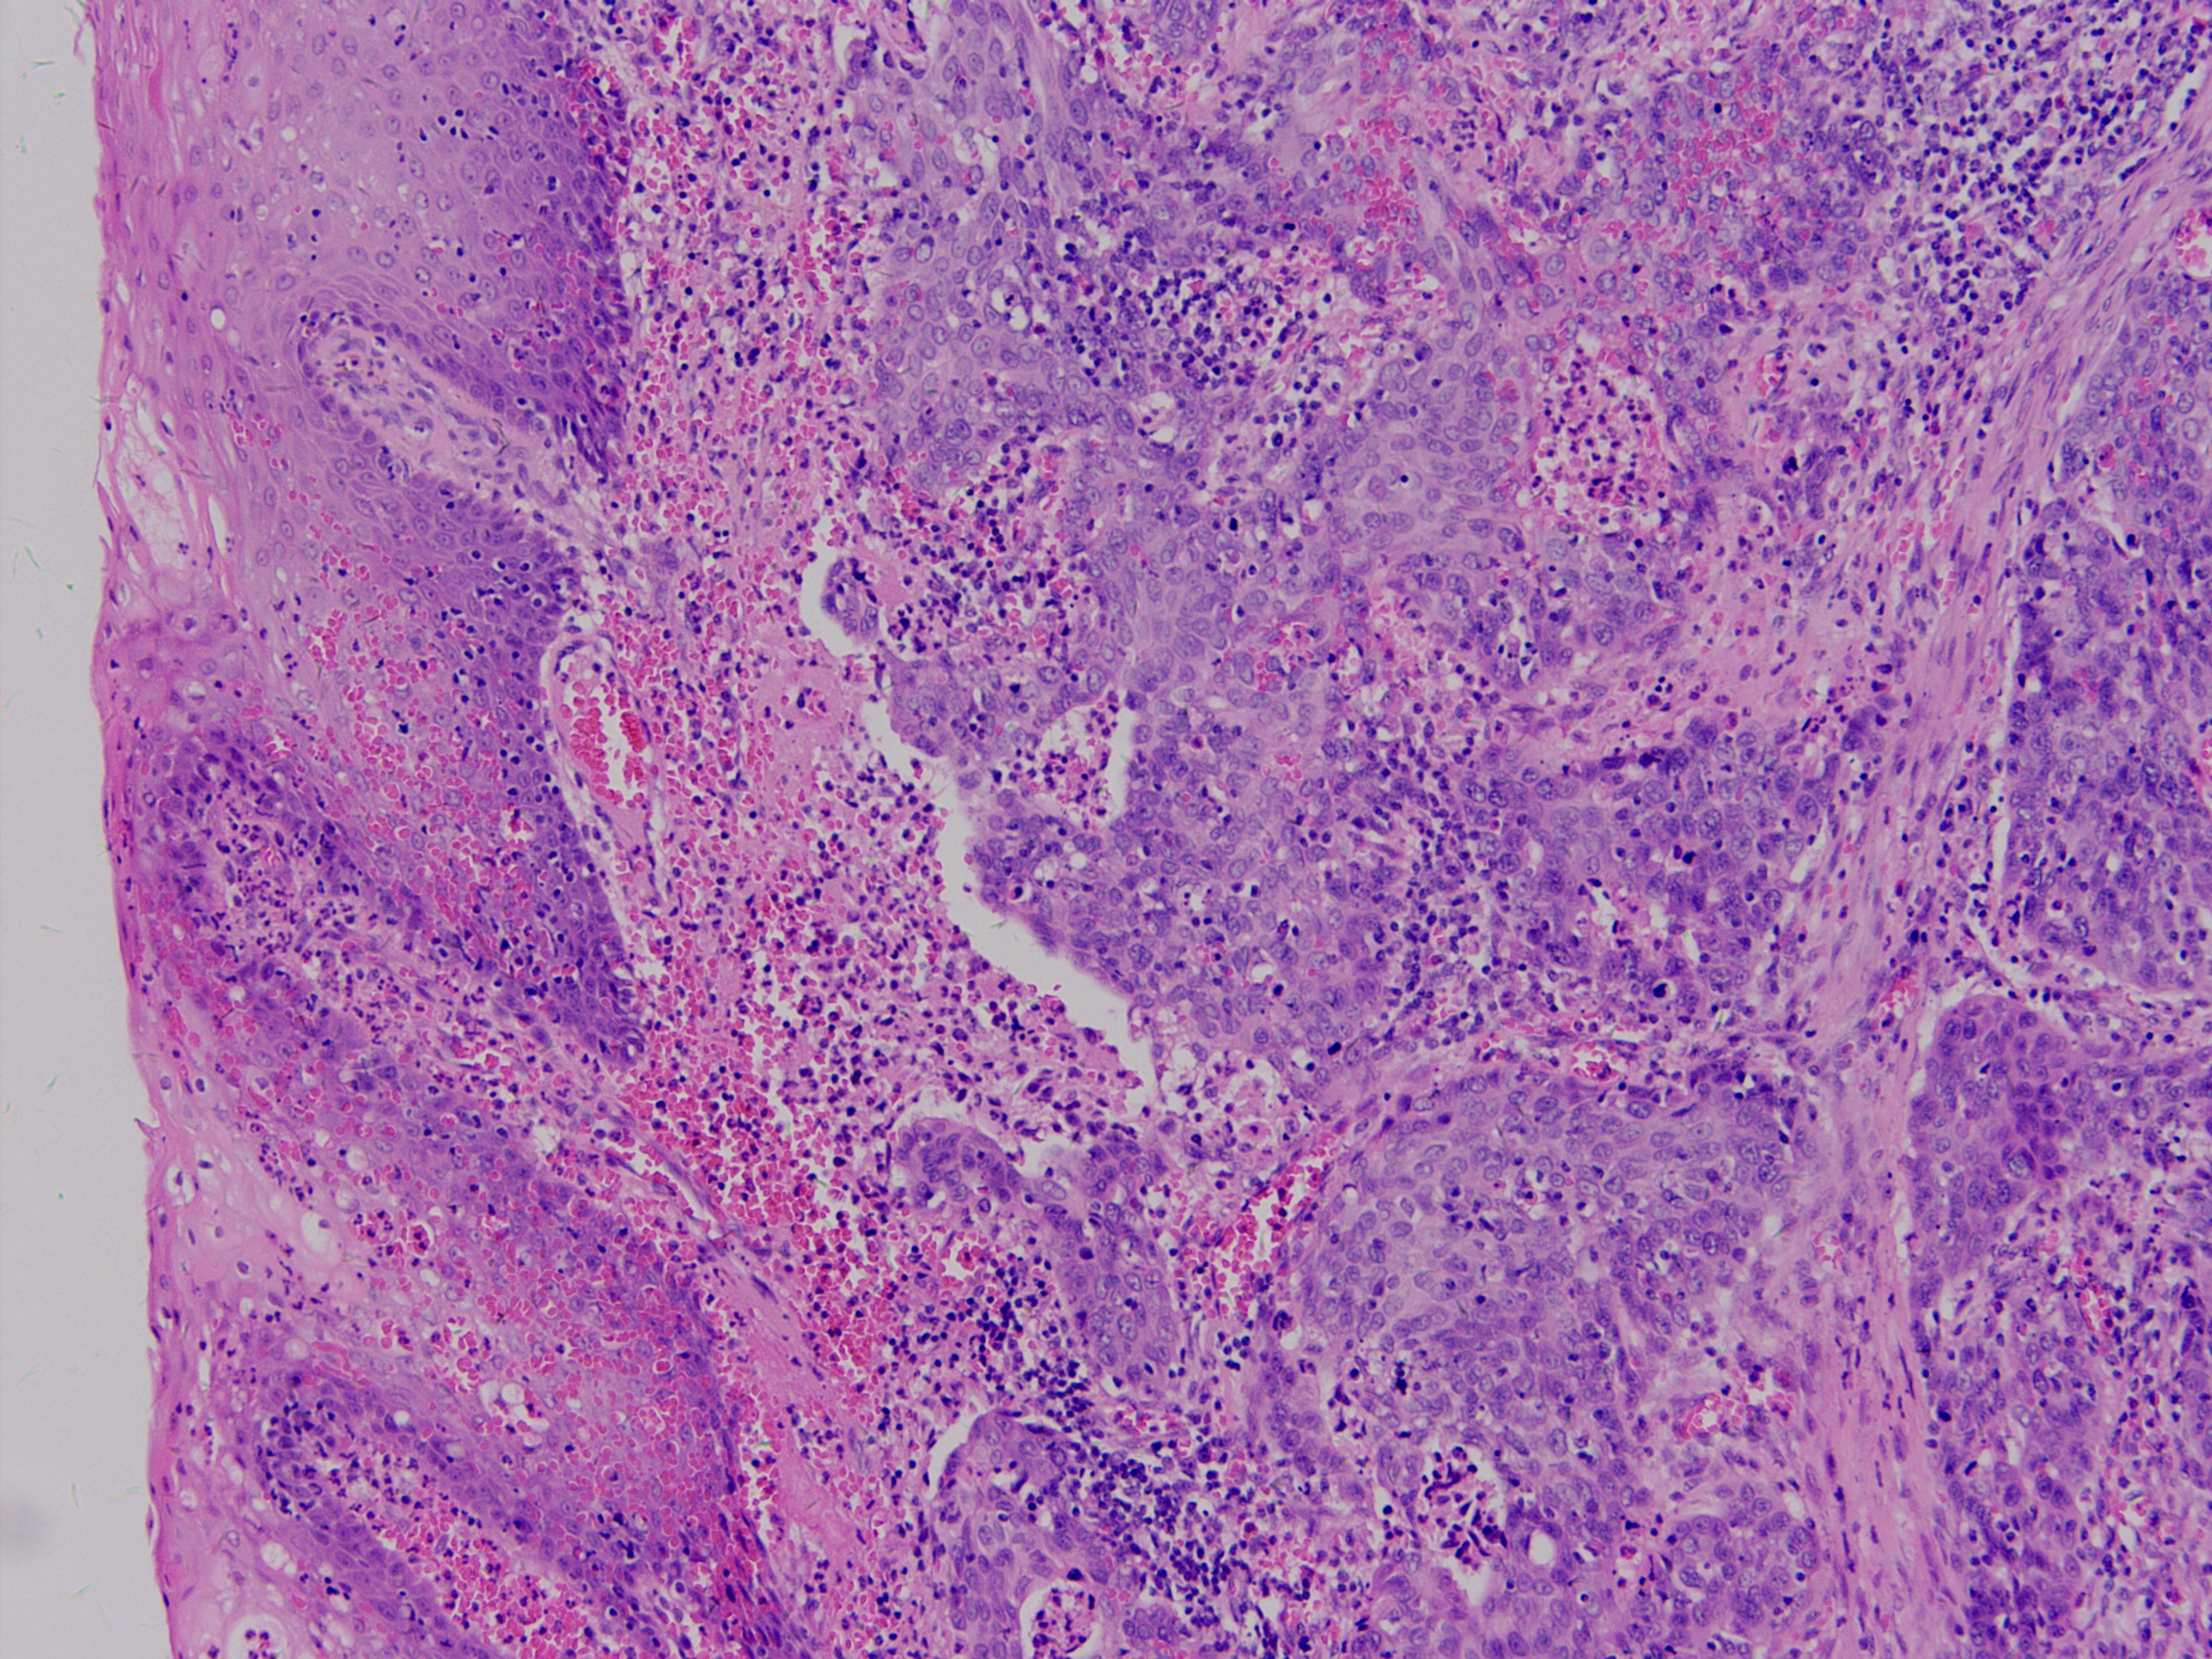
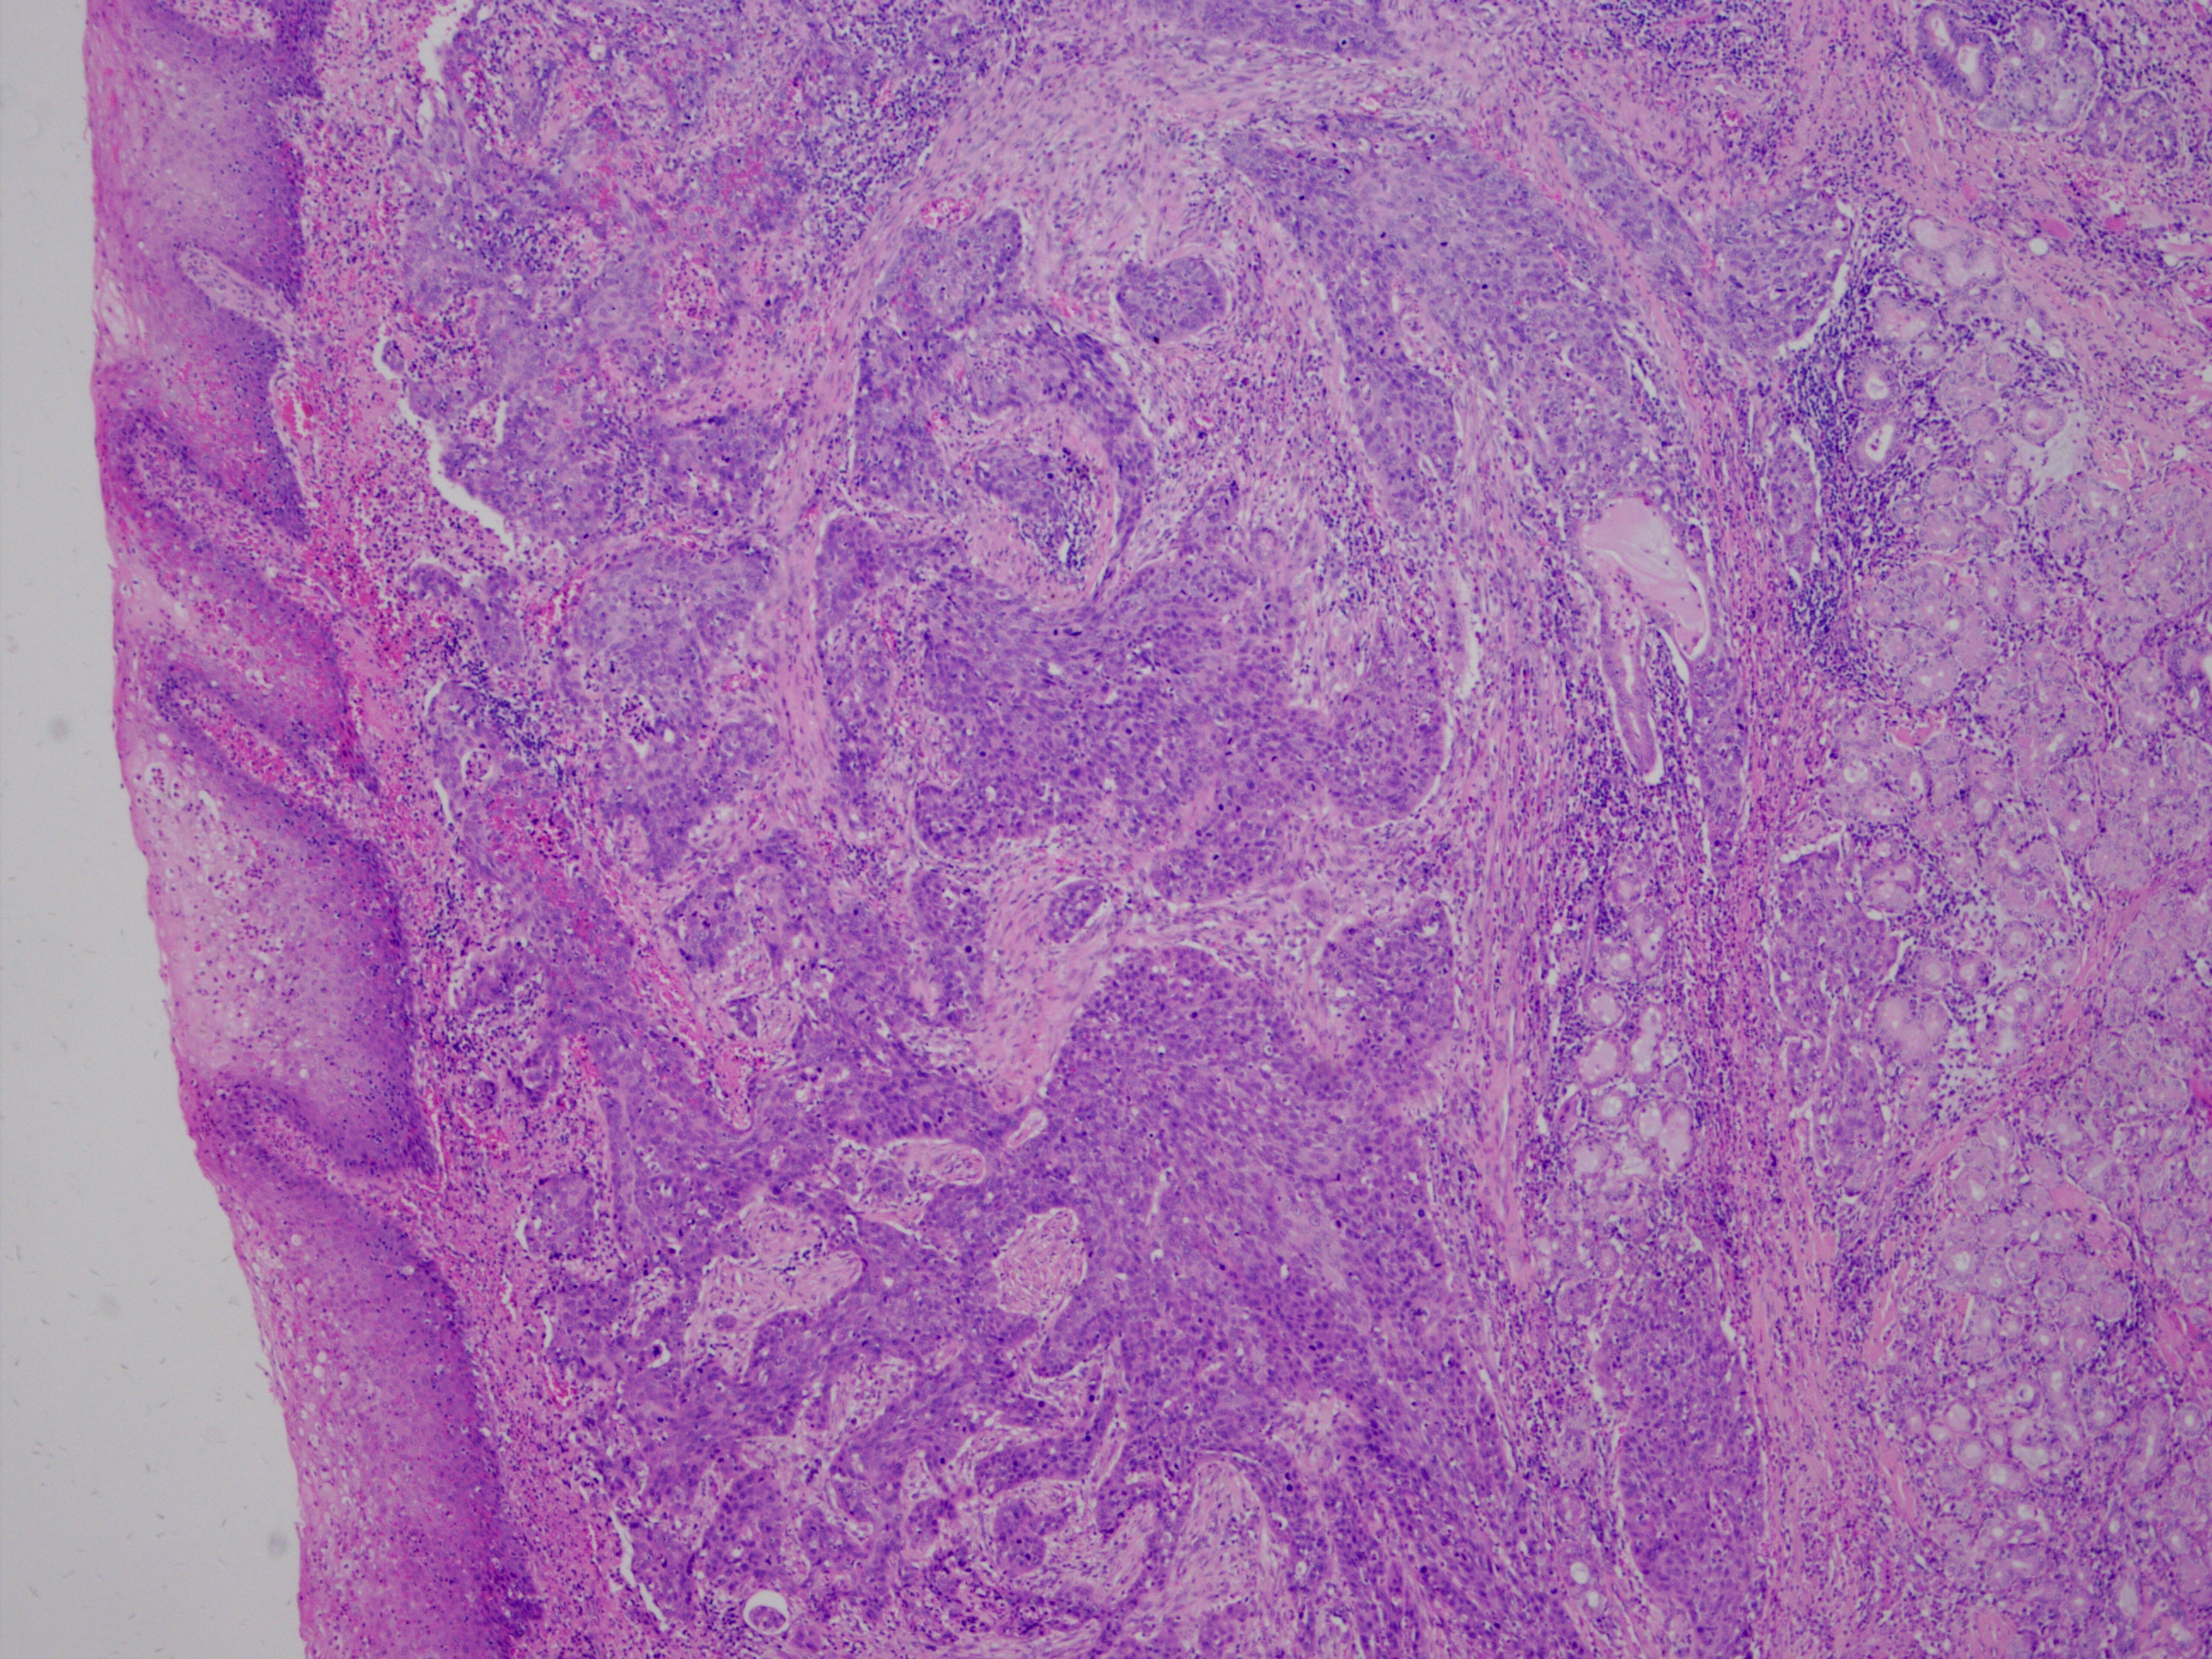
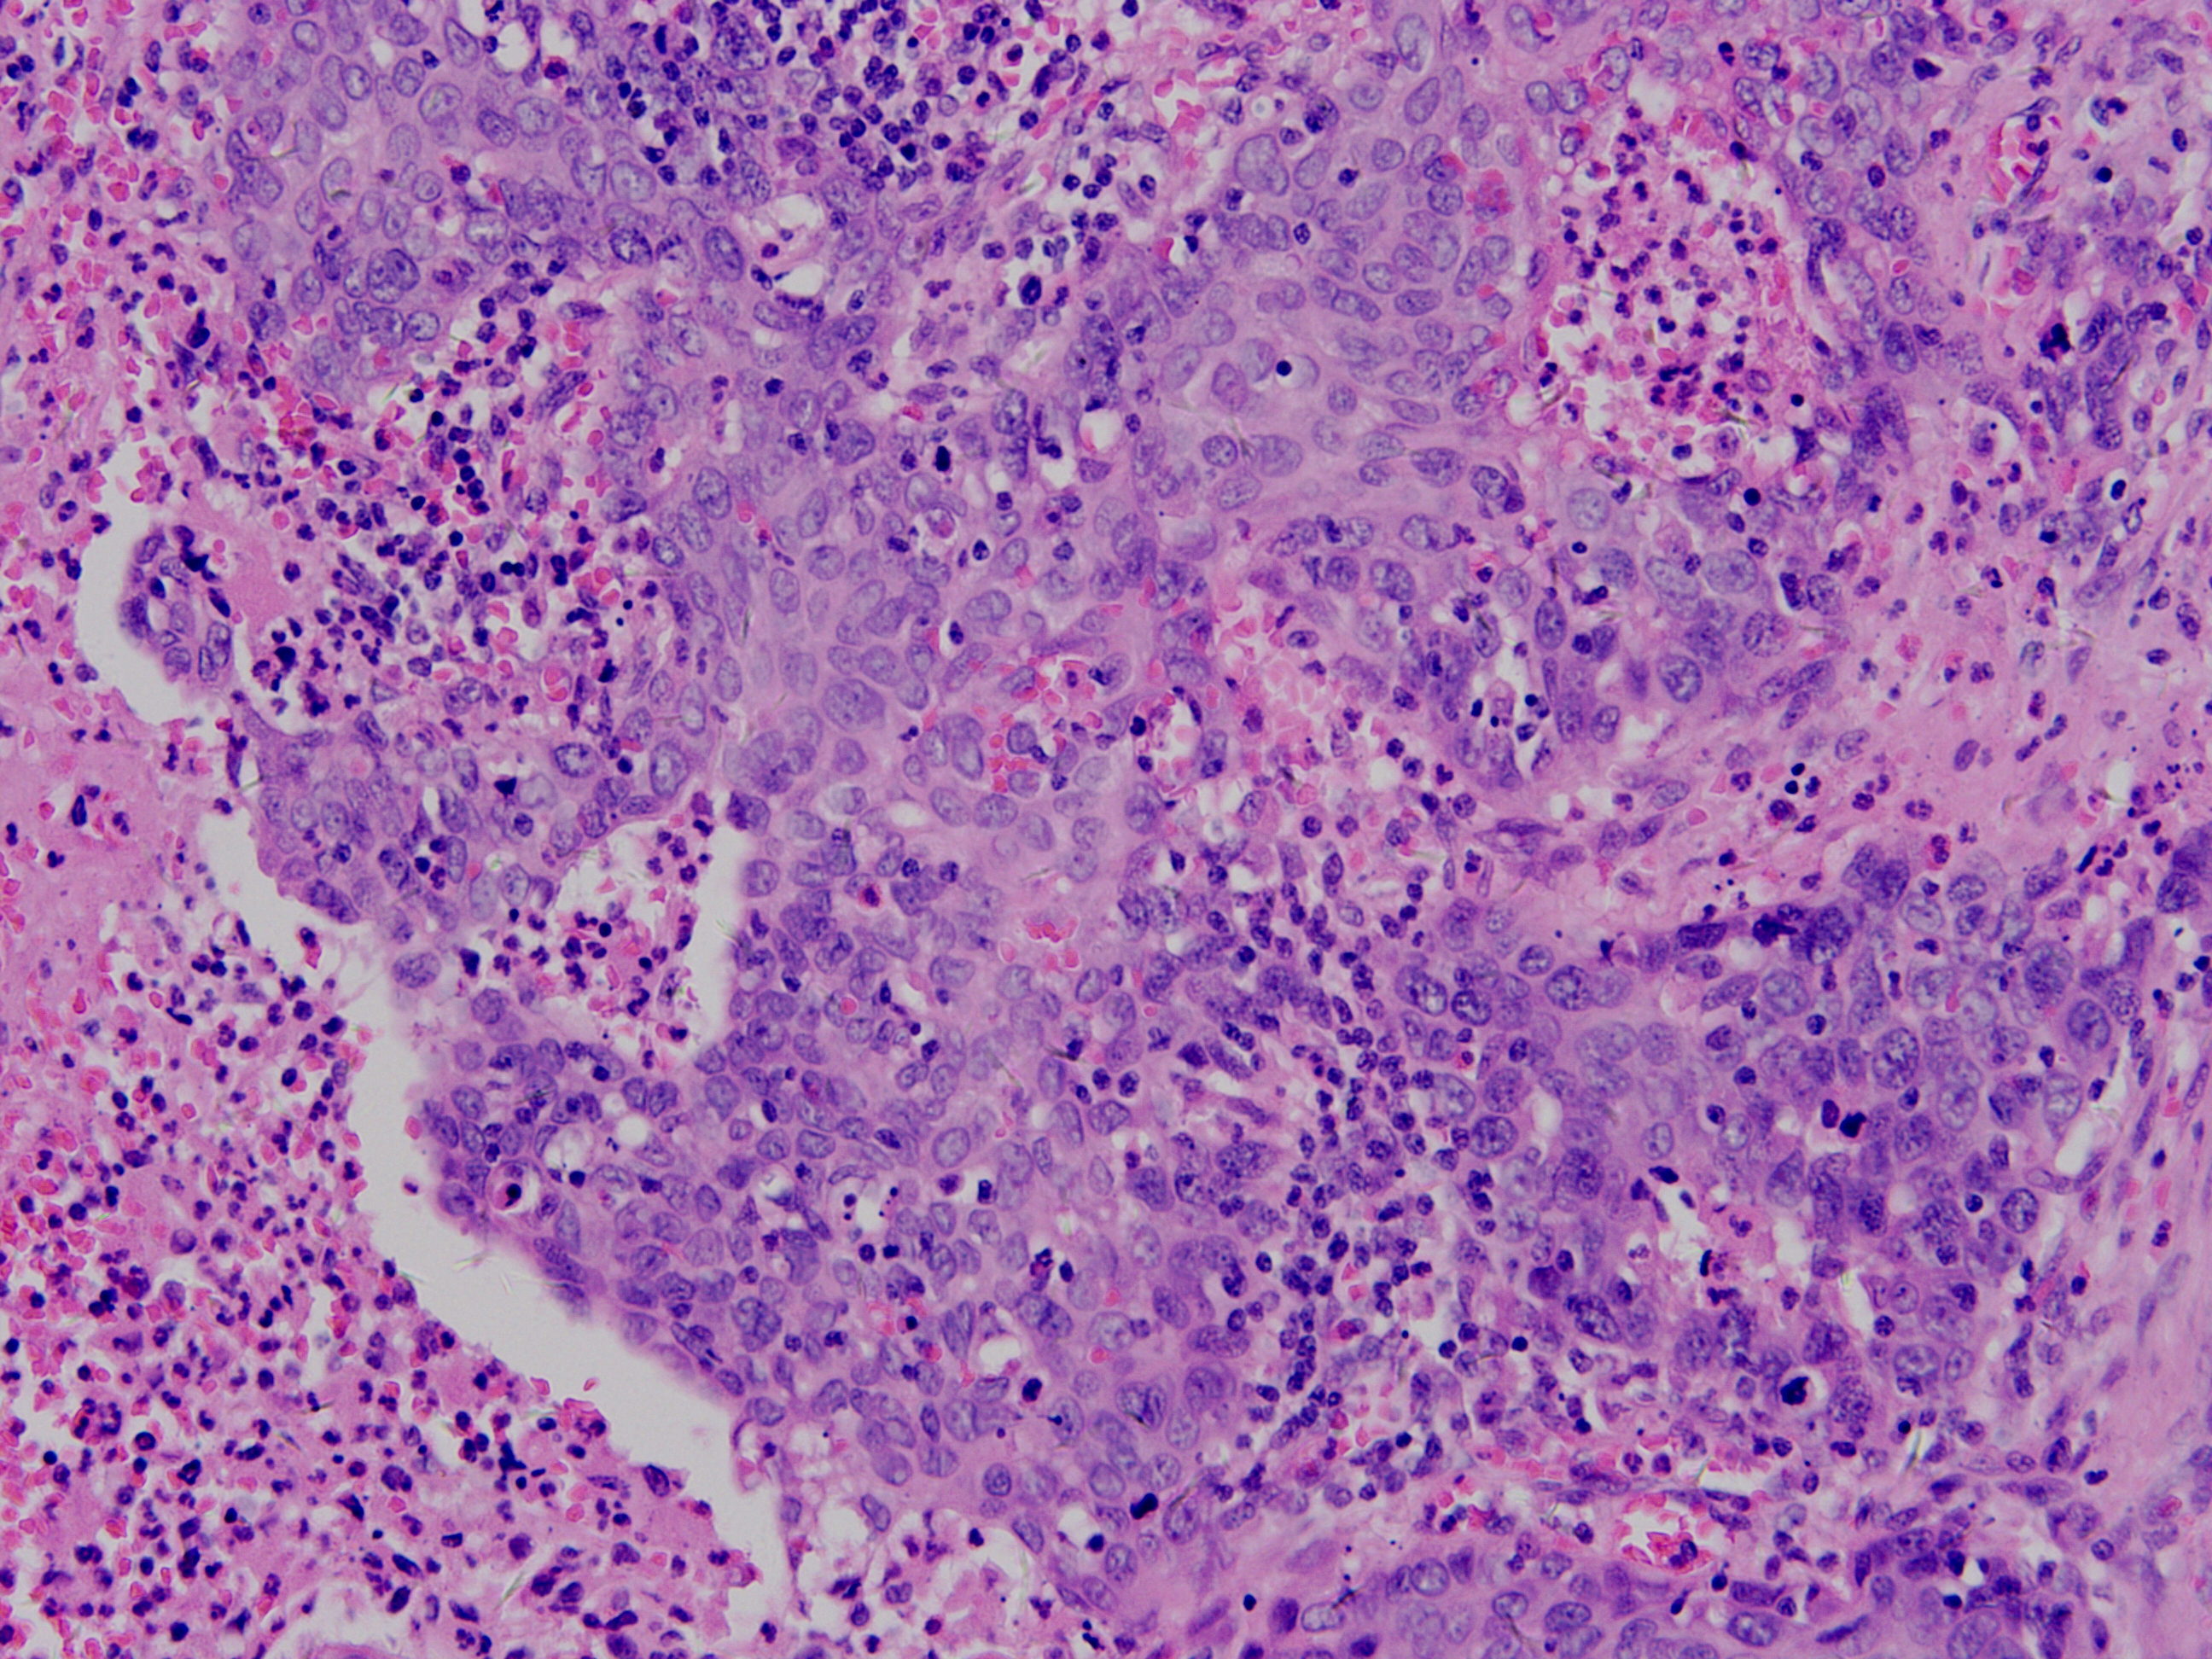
H&E-stained tissue from a patient who had surgery for a lesion of the tongue. The photos show the tumor at total magnifications of 100×, 40× and 200×, in that order.
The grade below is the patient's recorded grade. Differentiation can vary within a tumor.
The tumor was diagnosed as squamous cell carcinoma (SCC), poorly differentiated.